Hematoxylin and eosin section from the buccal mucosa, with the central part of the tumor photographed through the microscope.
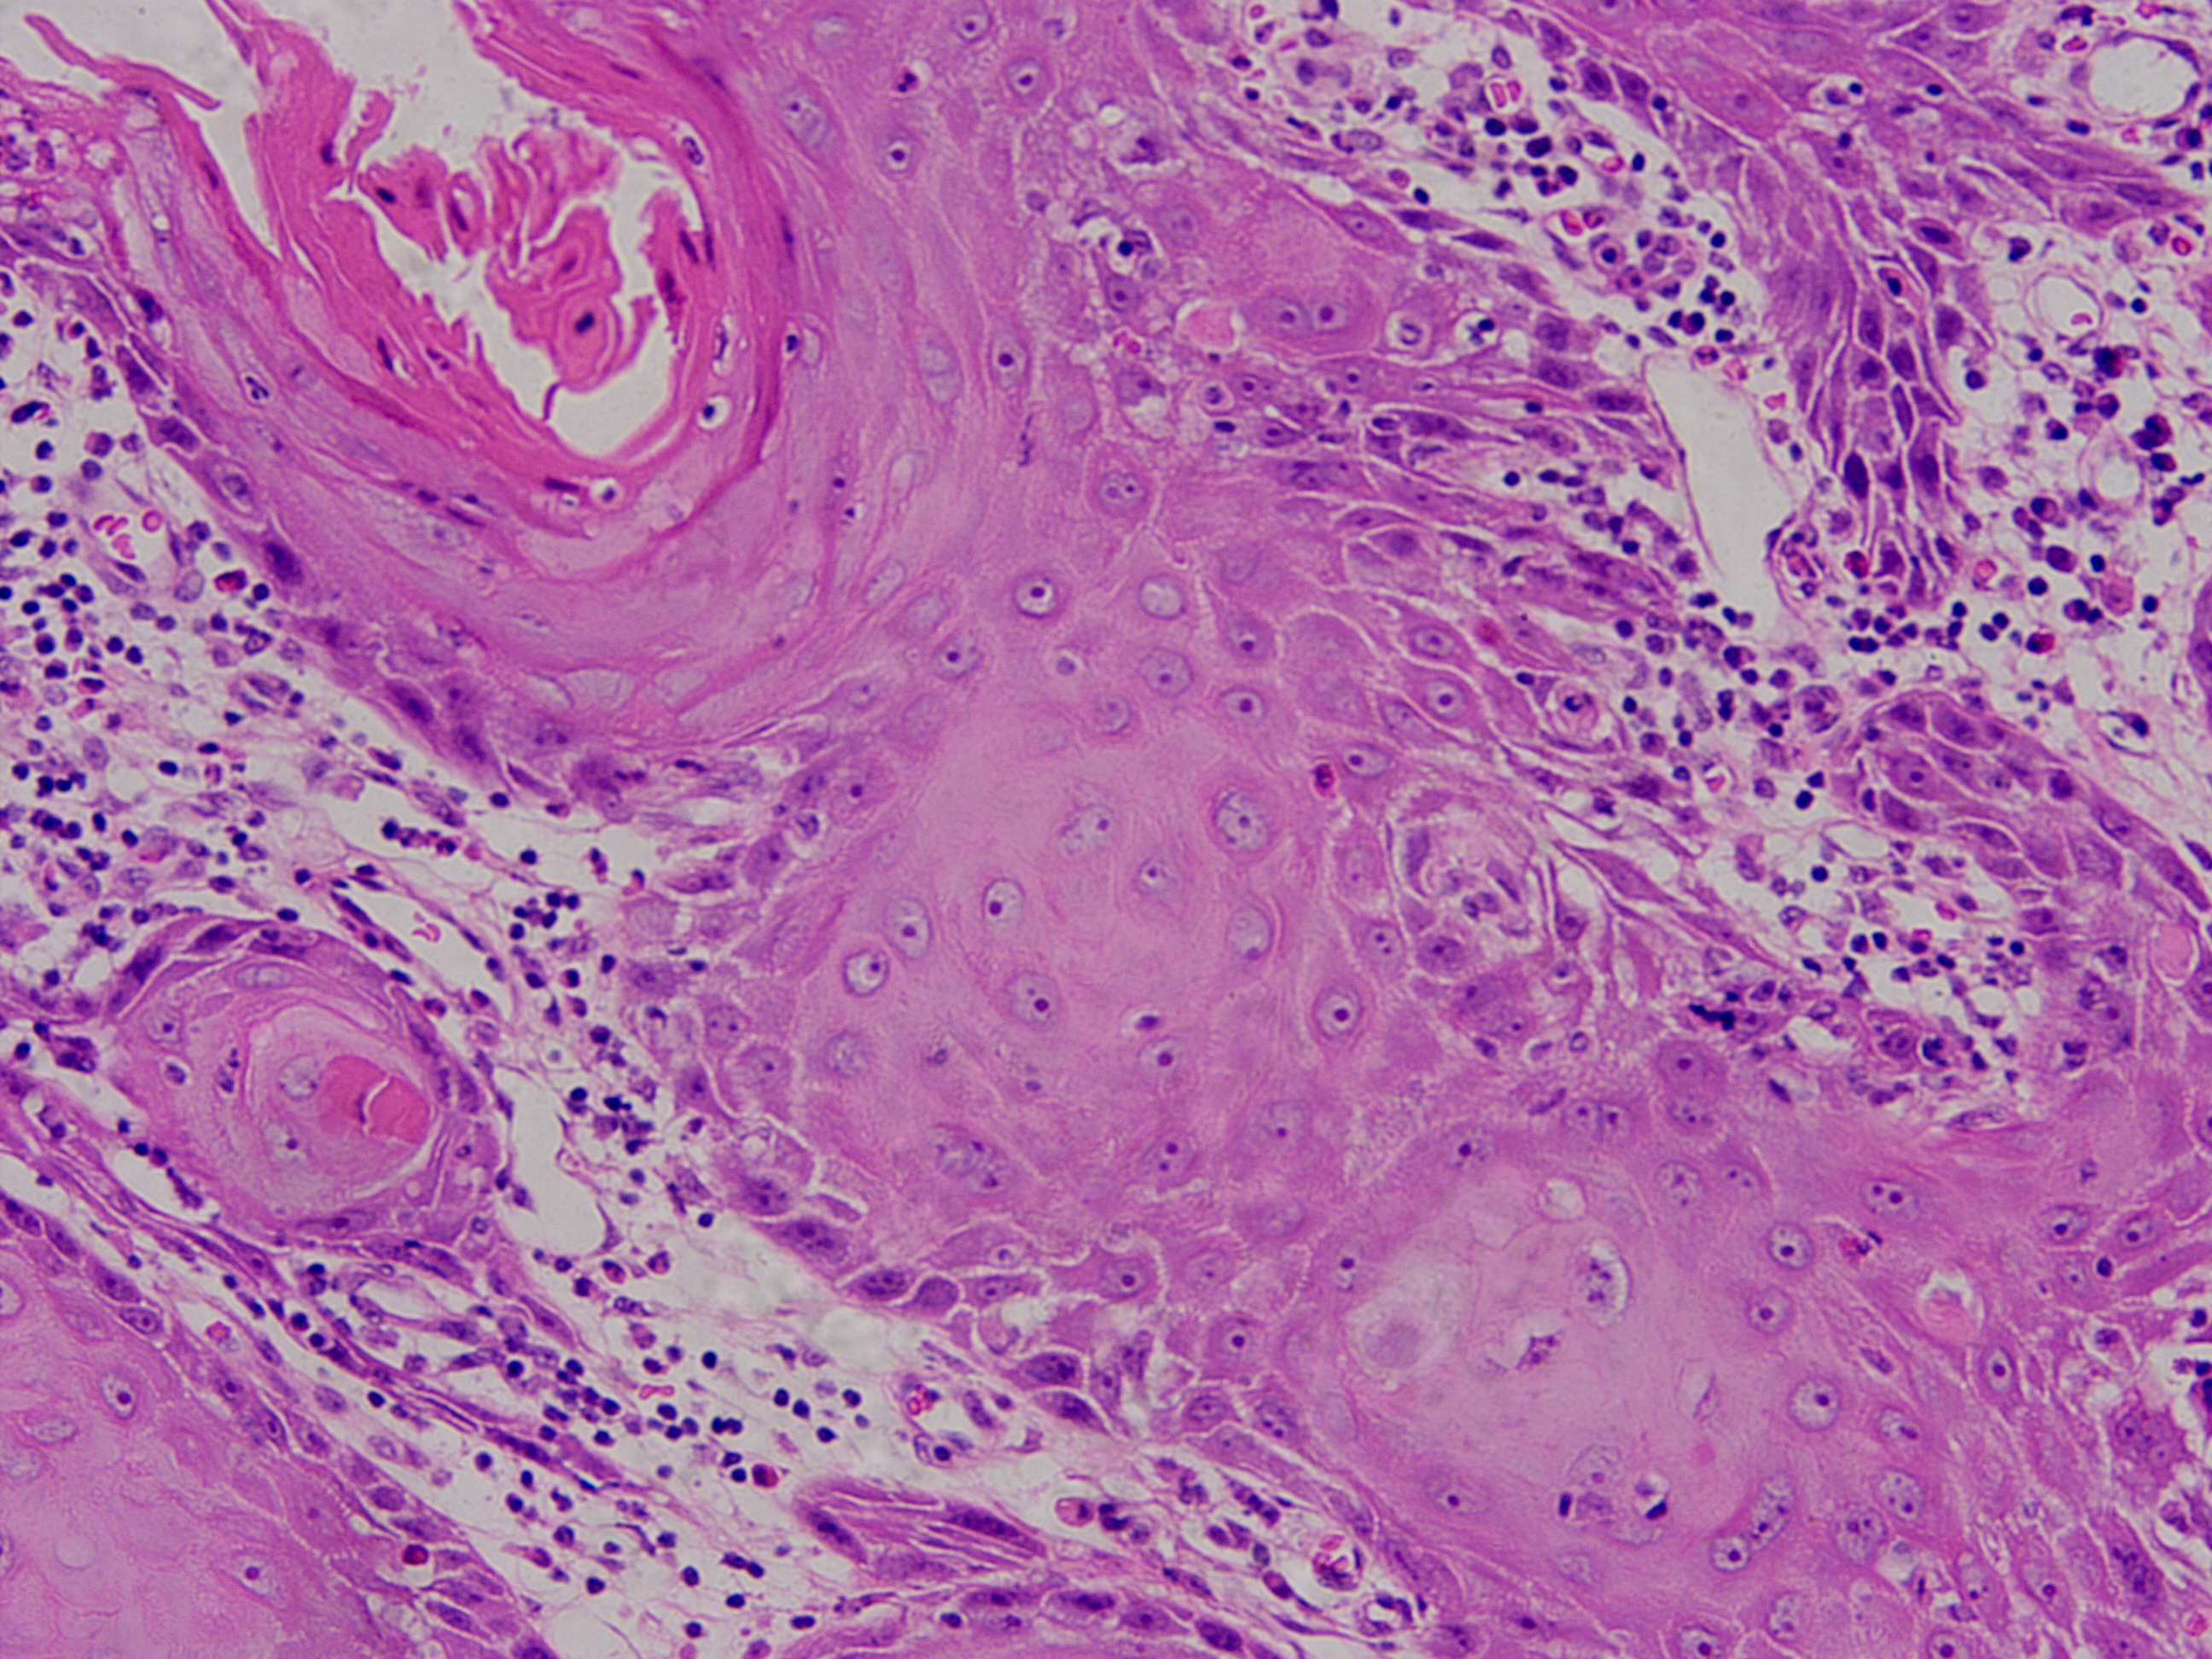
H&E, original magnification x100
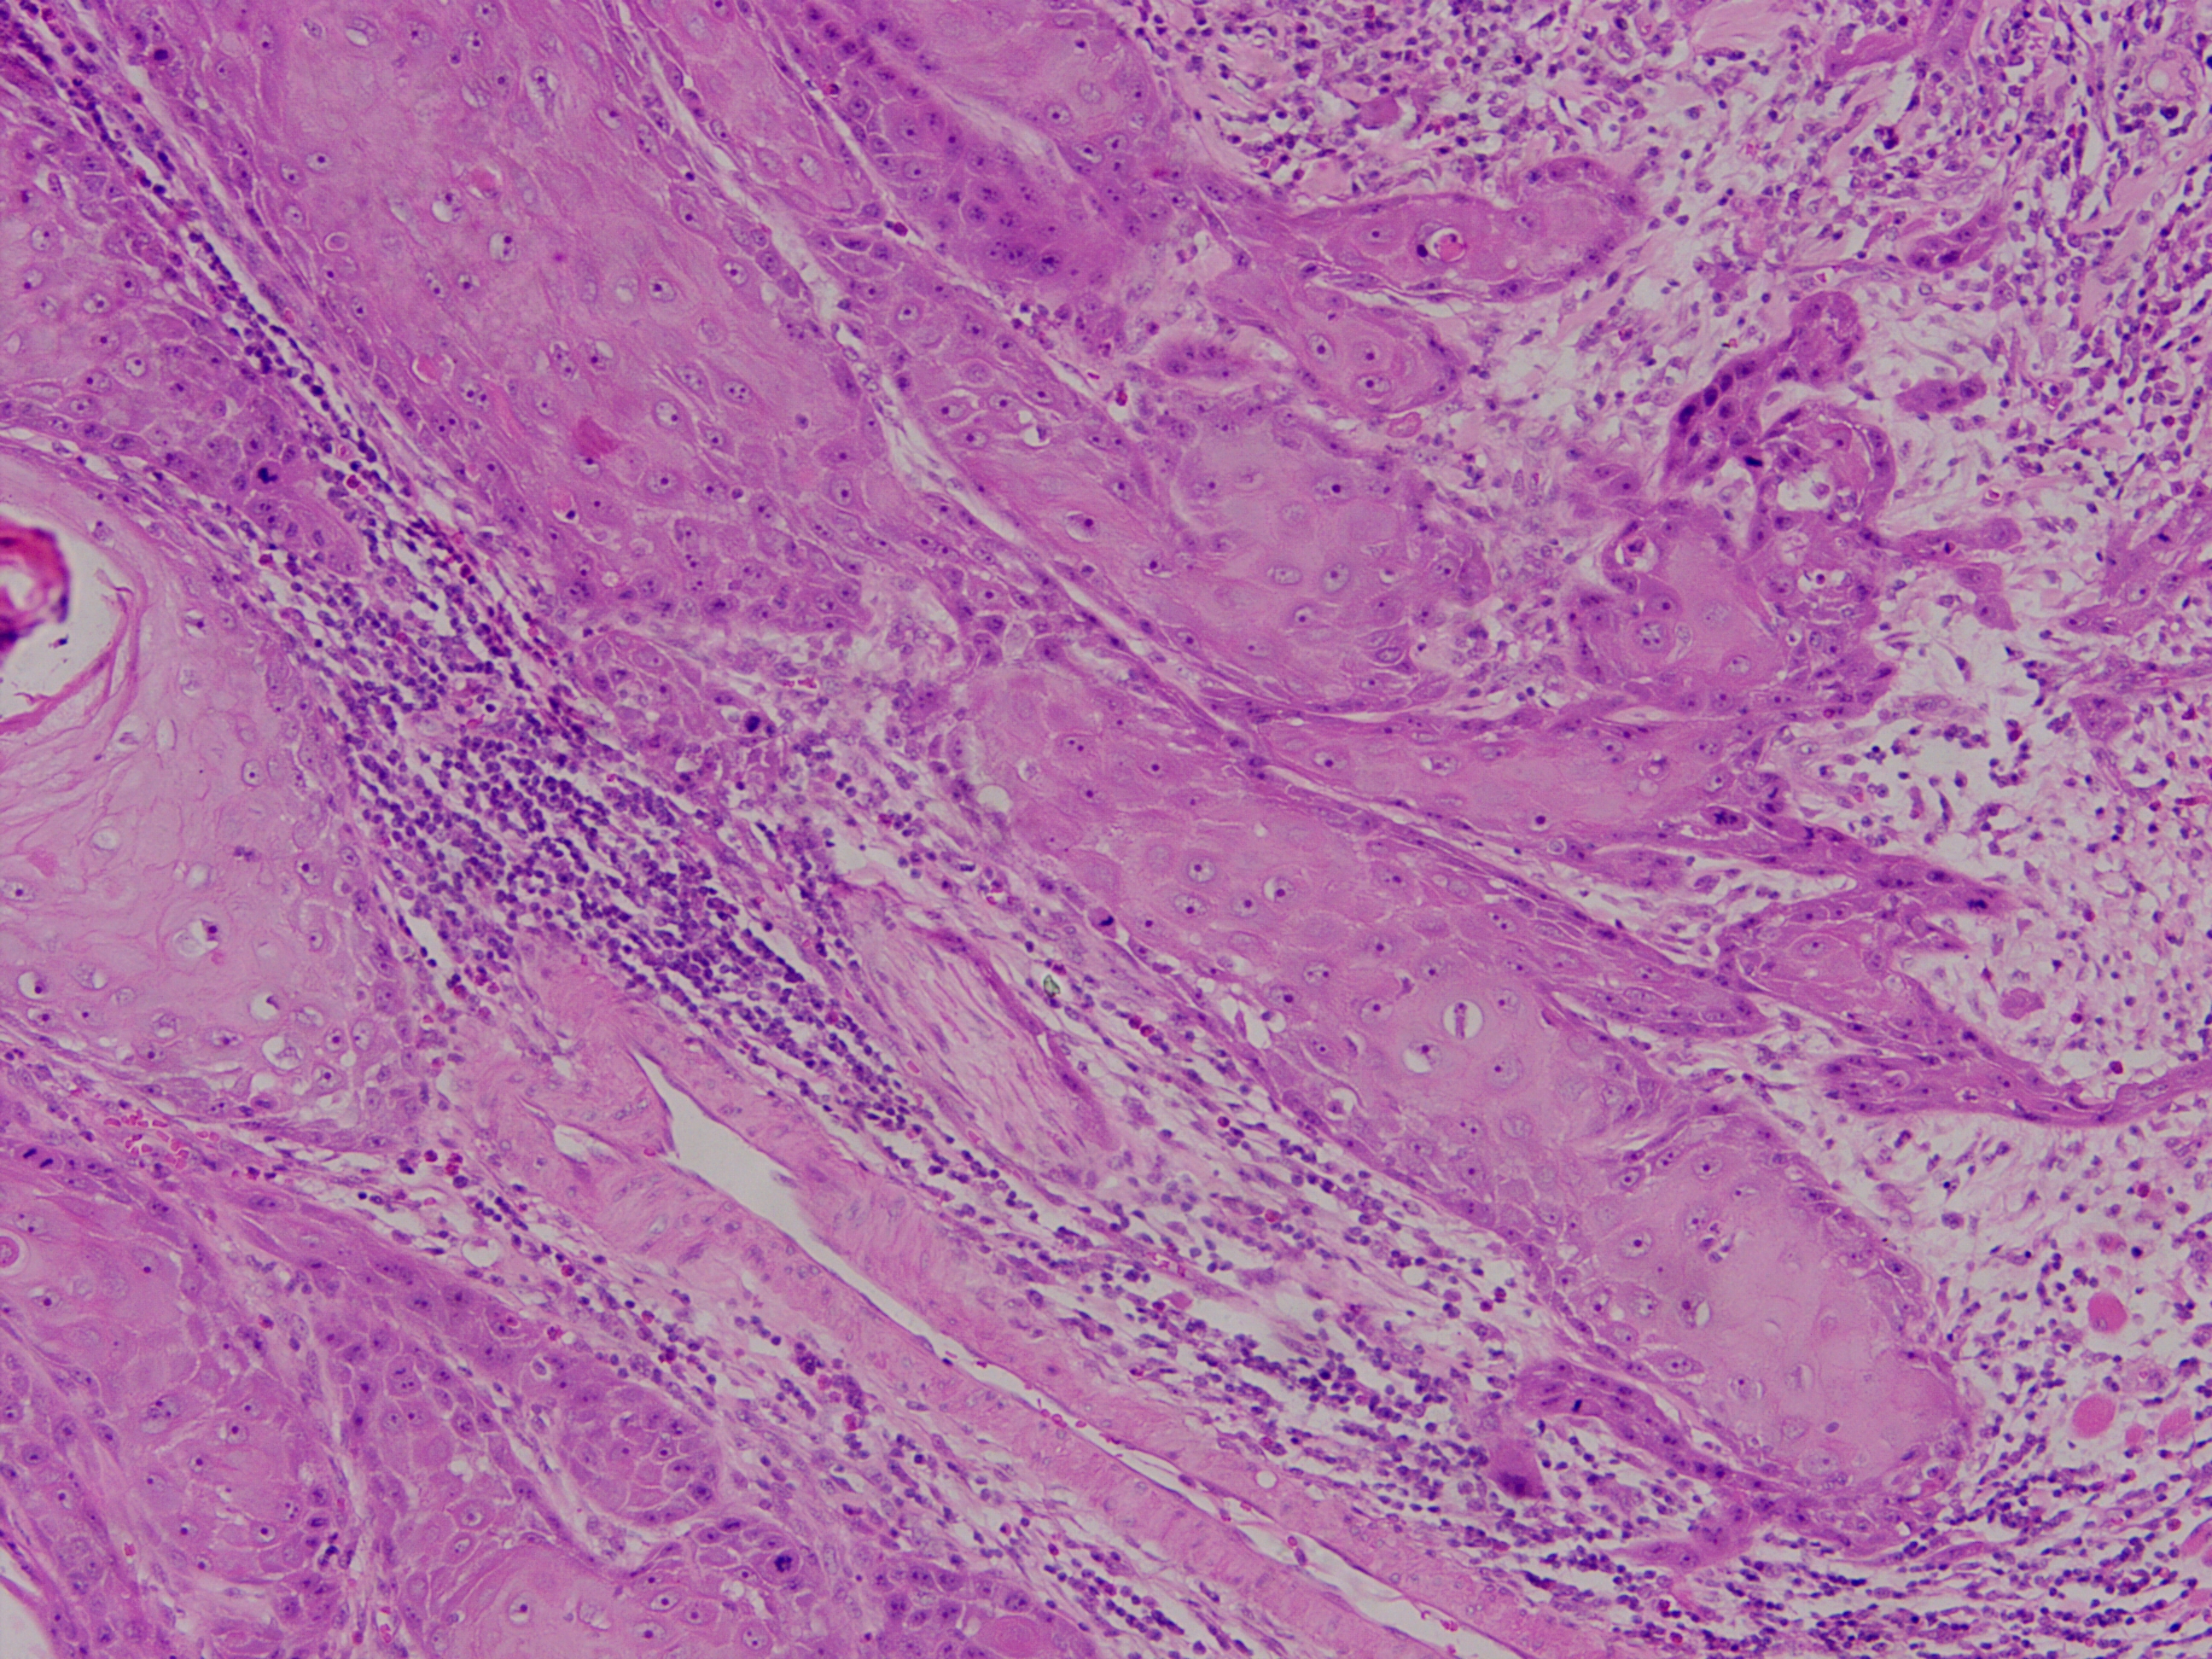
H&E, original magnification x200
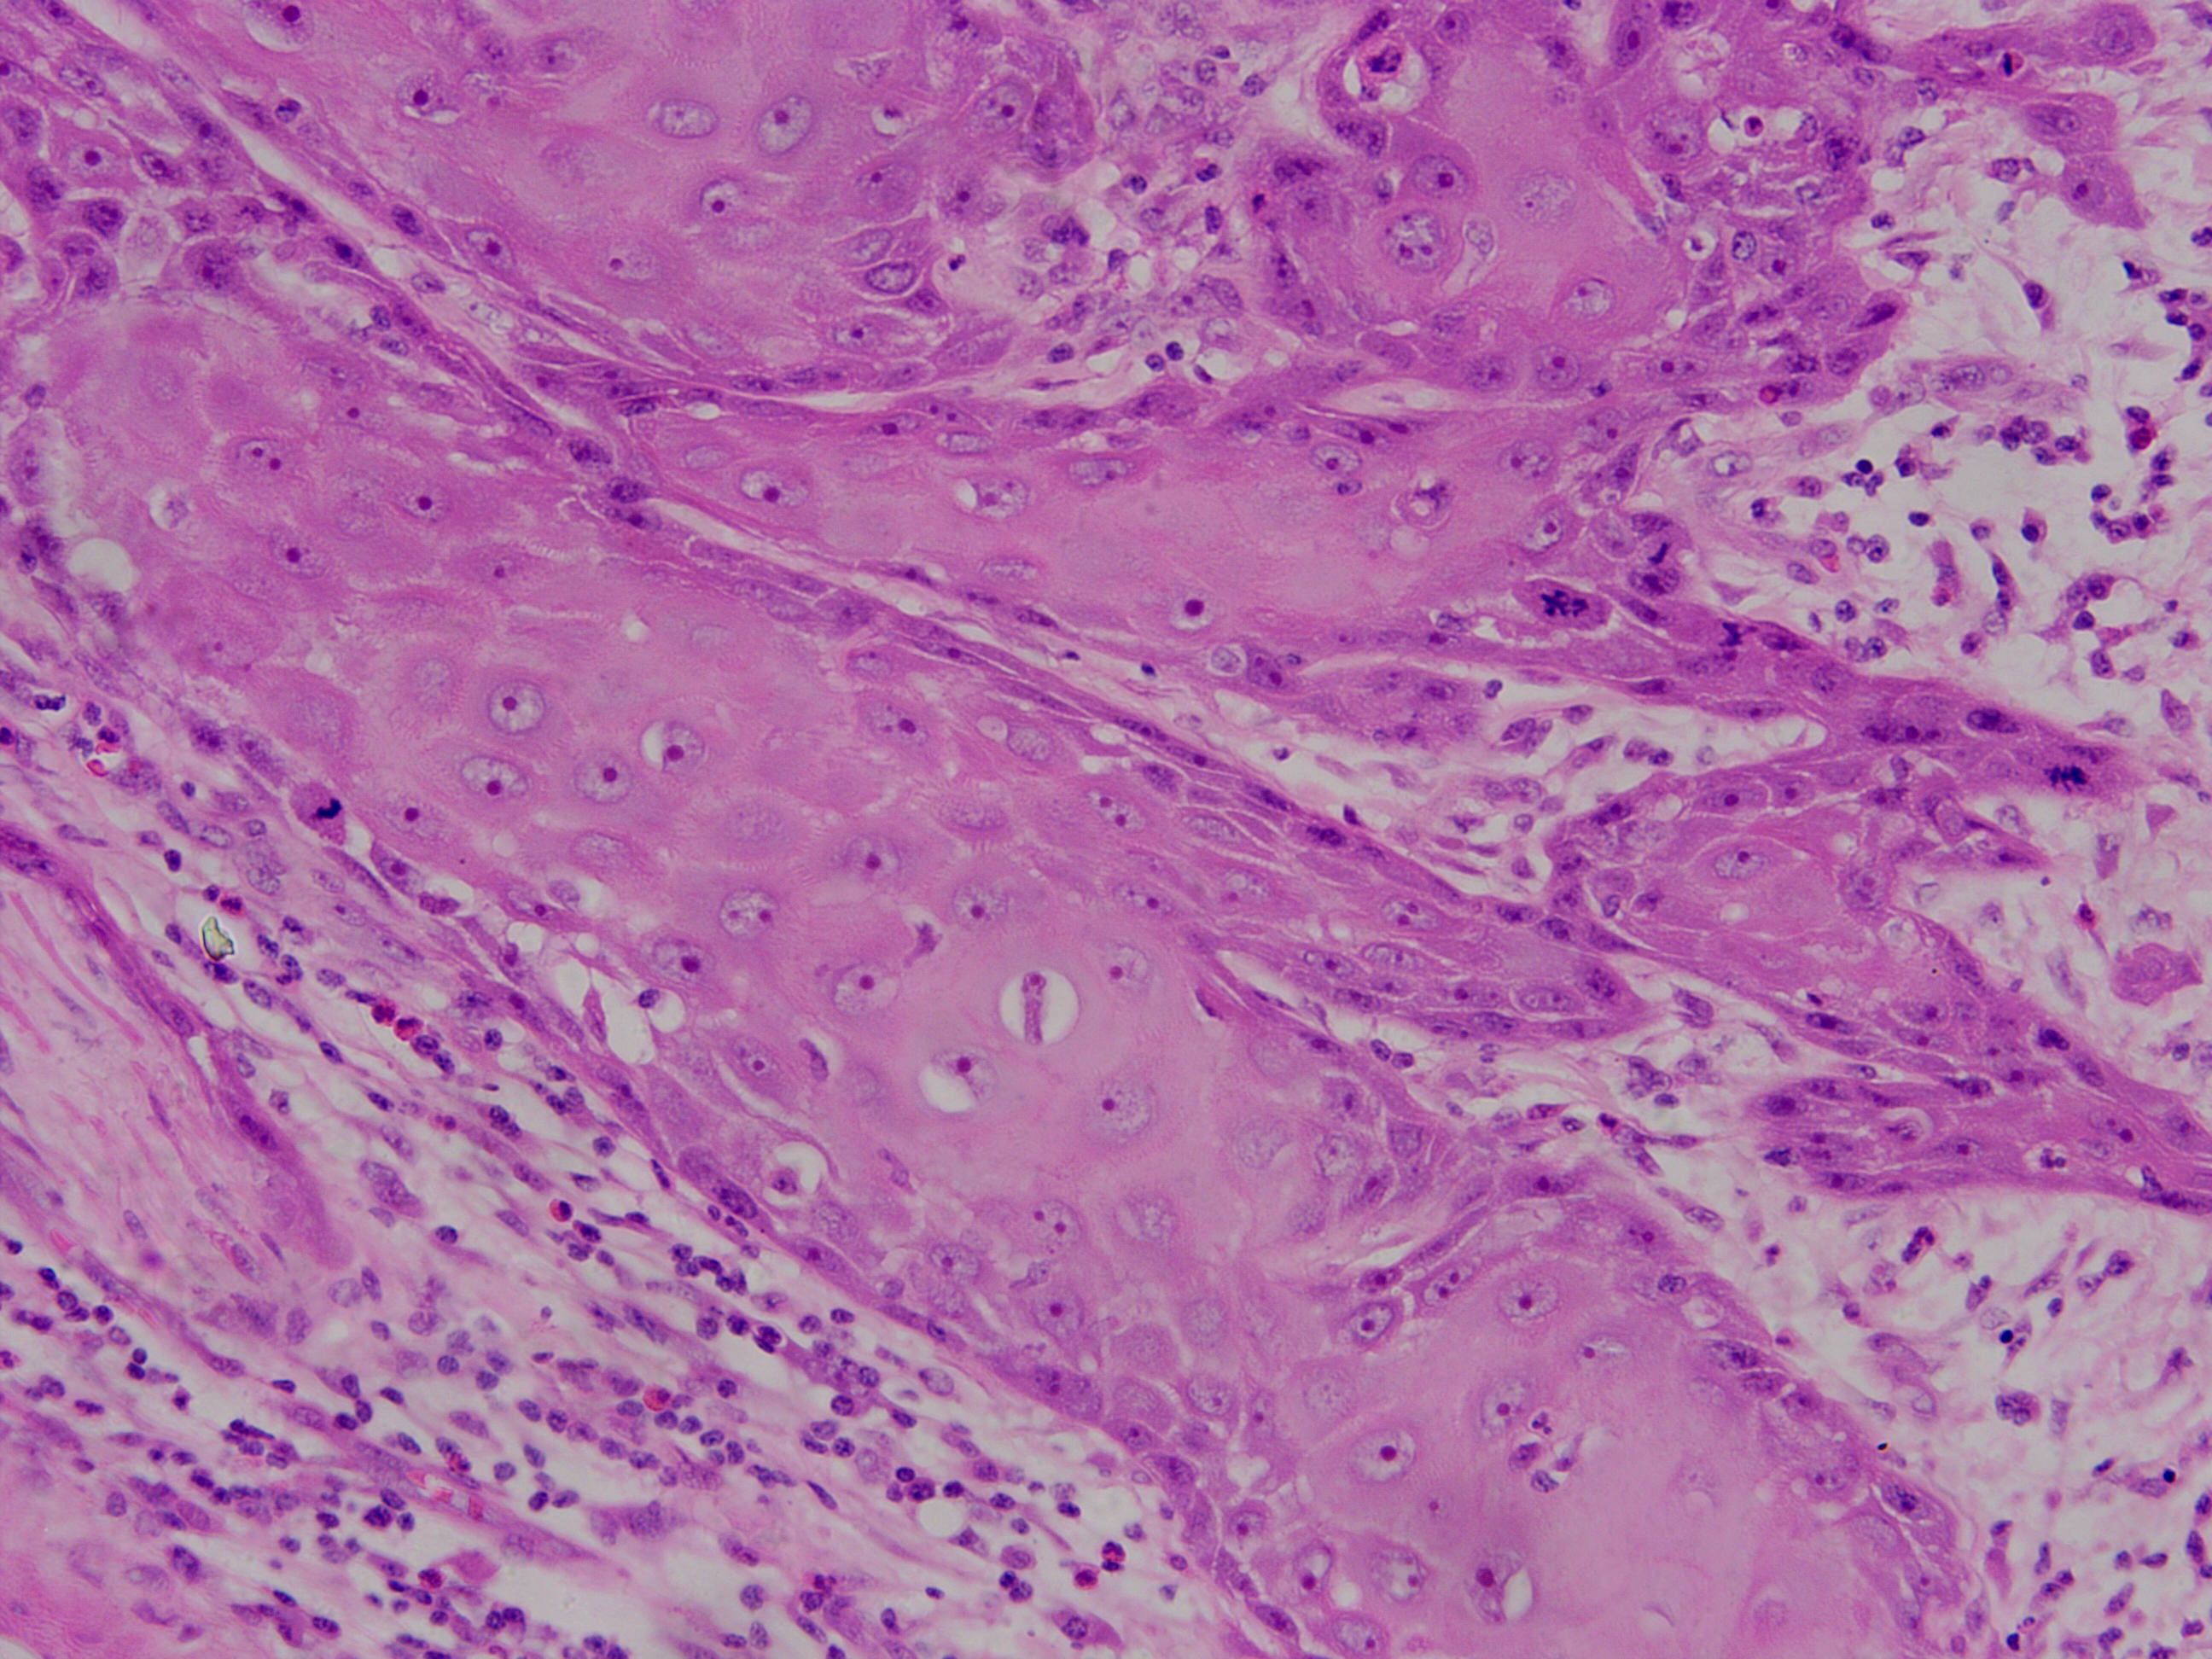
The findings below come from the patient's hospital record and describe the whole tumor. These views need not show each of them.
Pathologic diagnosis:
Squamous cell carcinoma, well differentiated.
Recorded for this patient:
The record shows no vascular invasion, perineural invasion (PNI) or lymph node metastasis. The record gives the resection margin as clear of tumor.